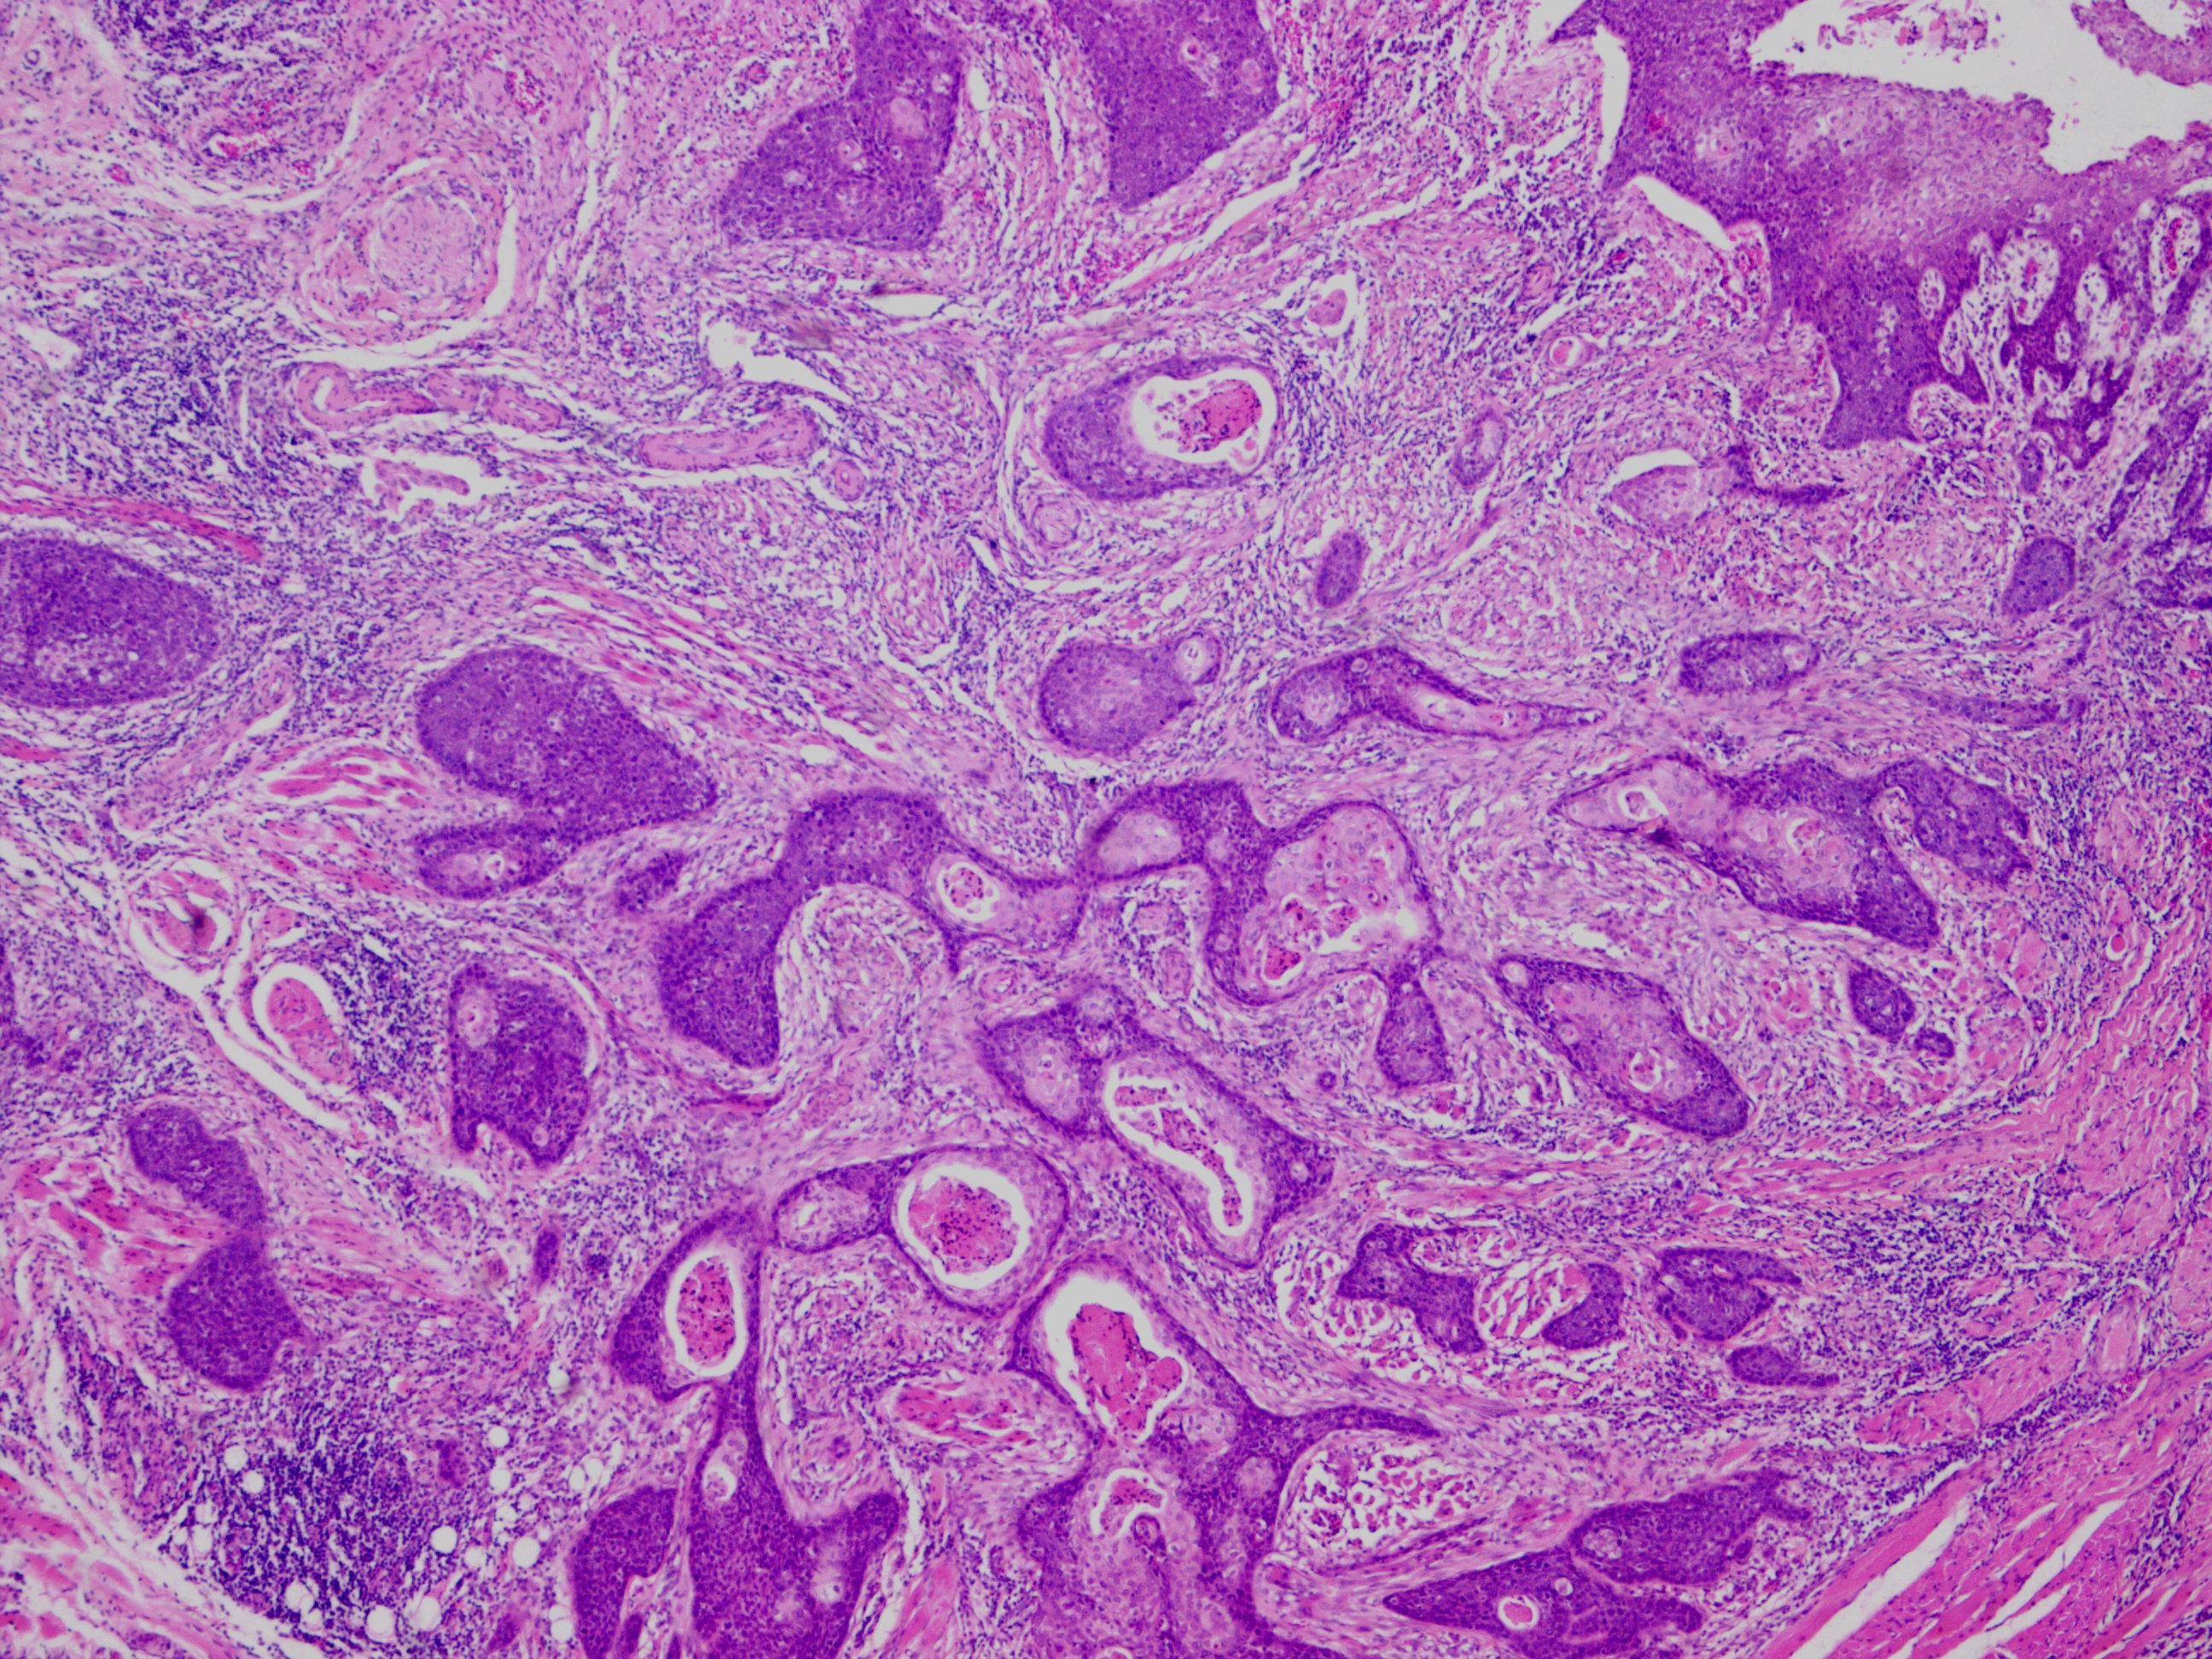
Figure 1. H&E, original magnification ×40.
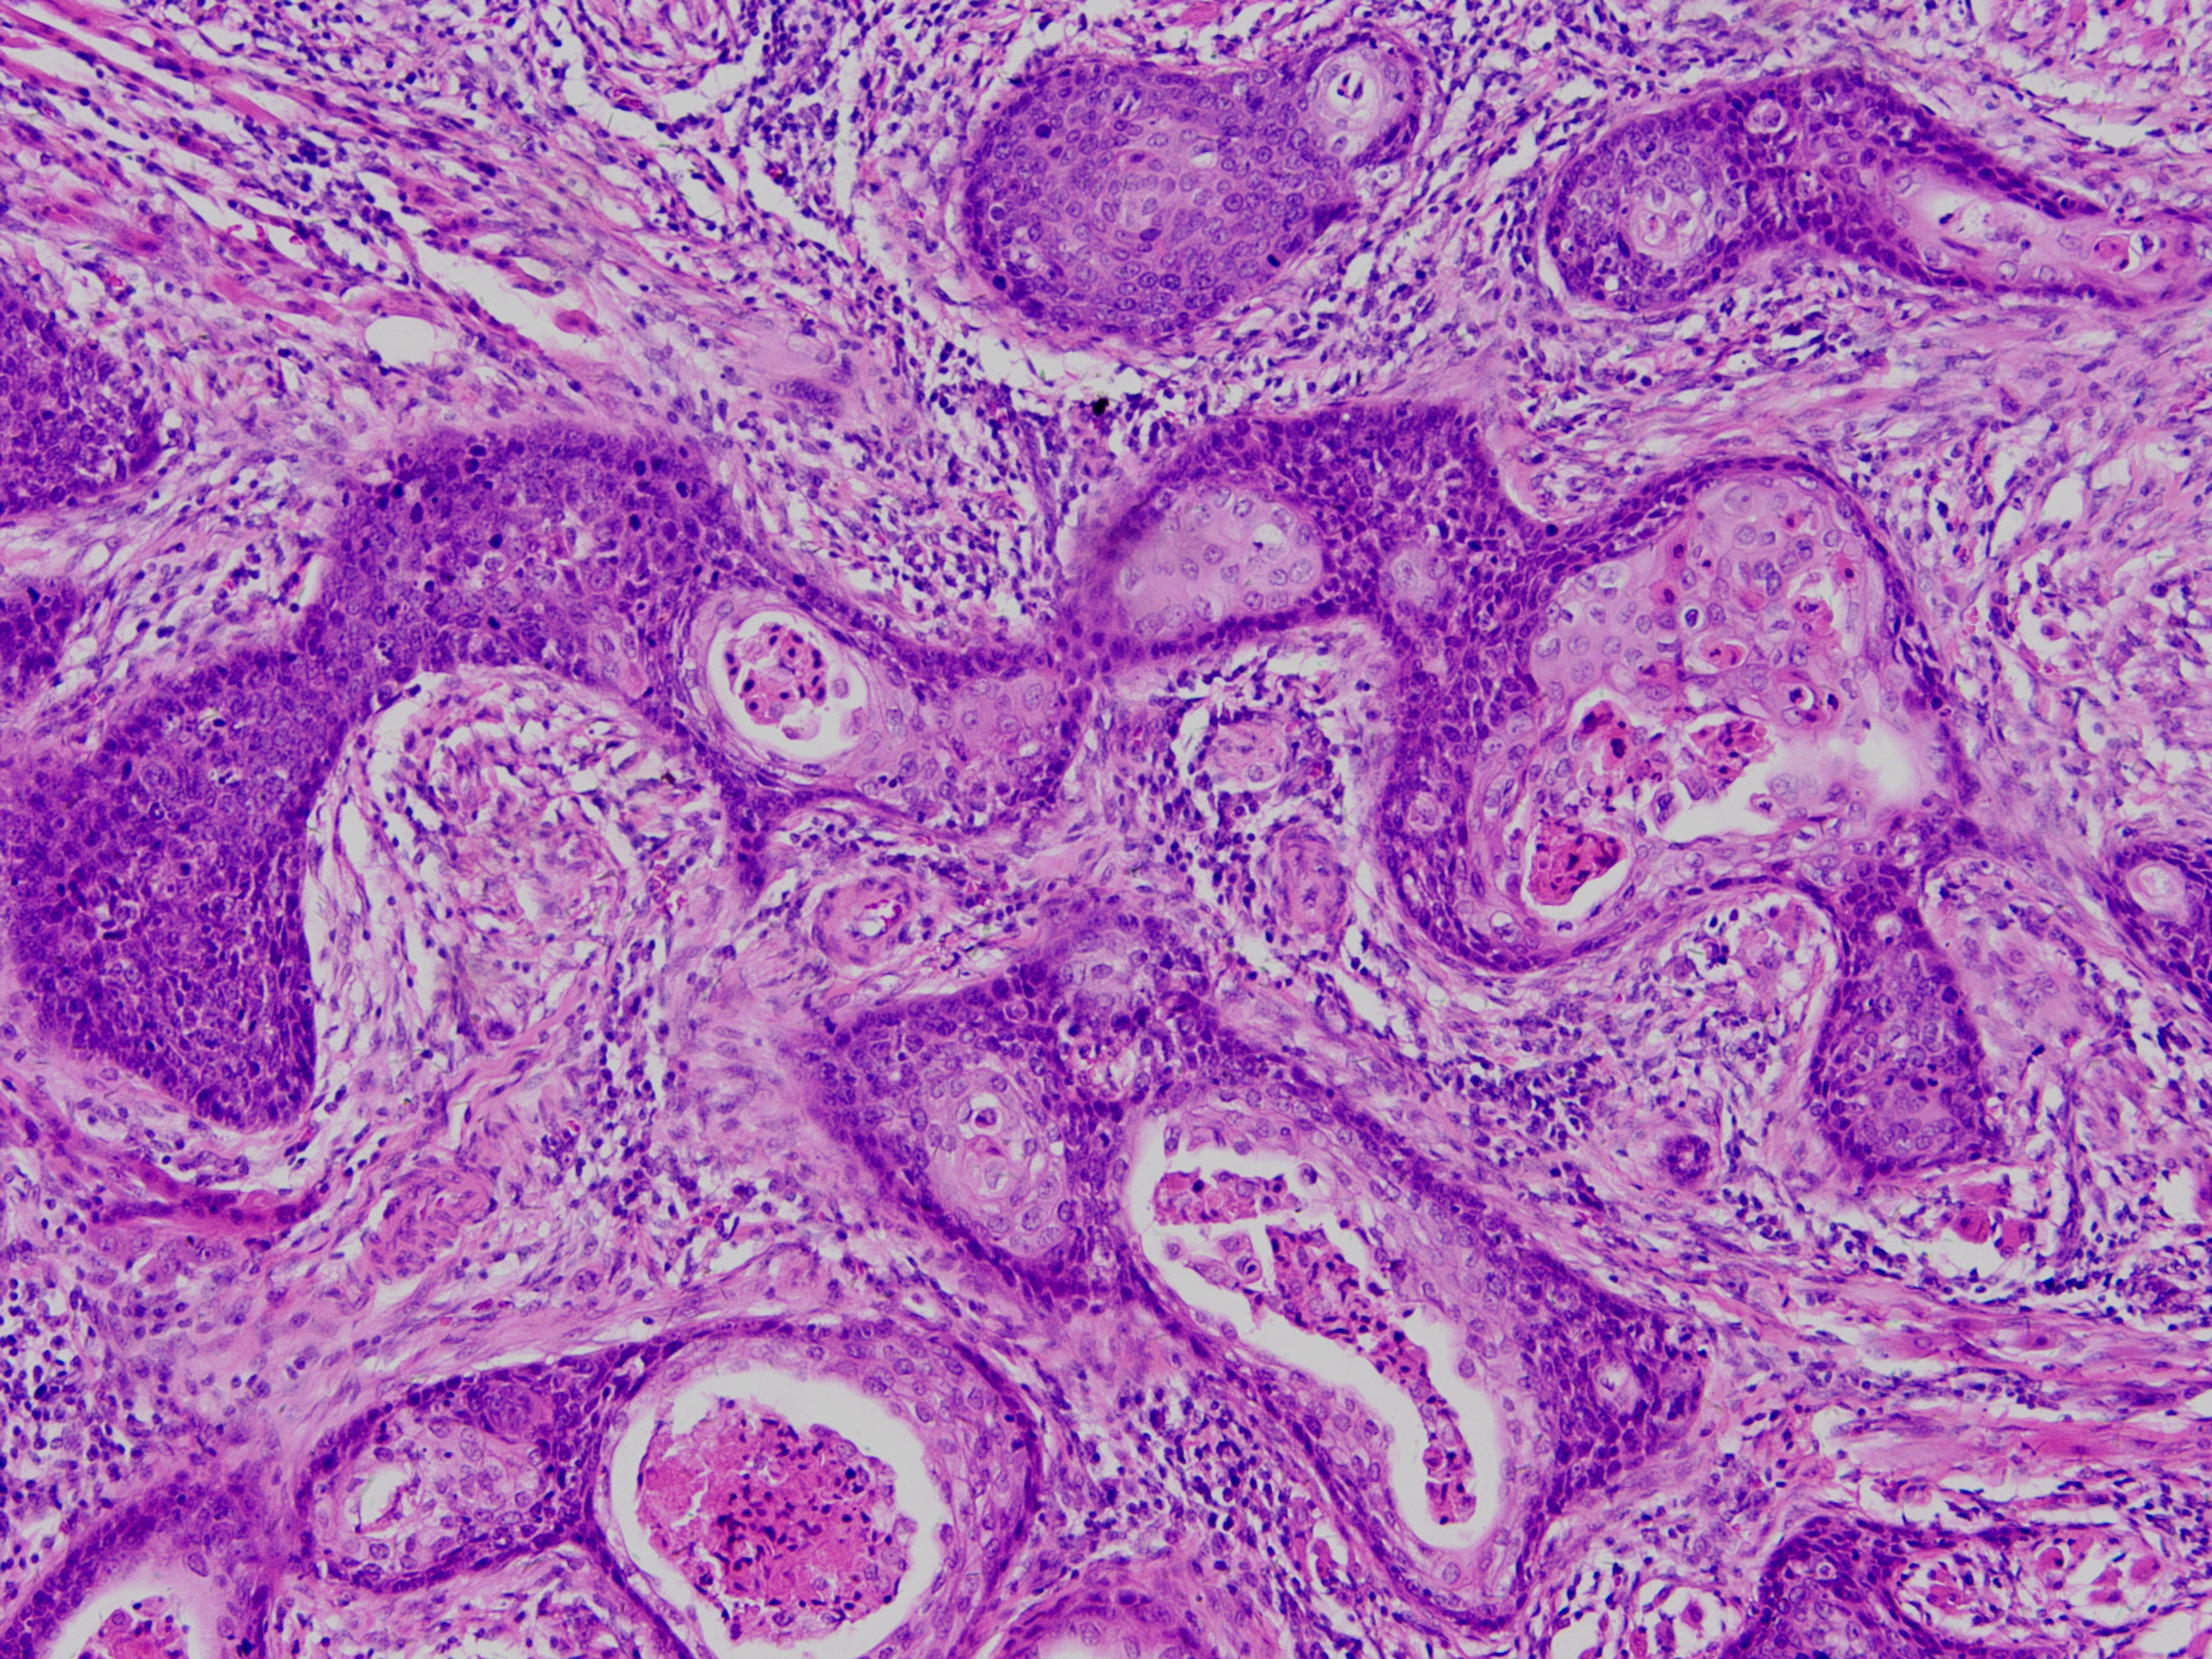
Figure 2. H&E, original magnification ×100.
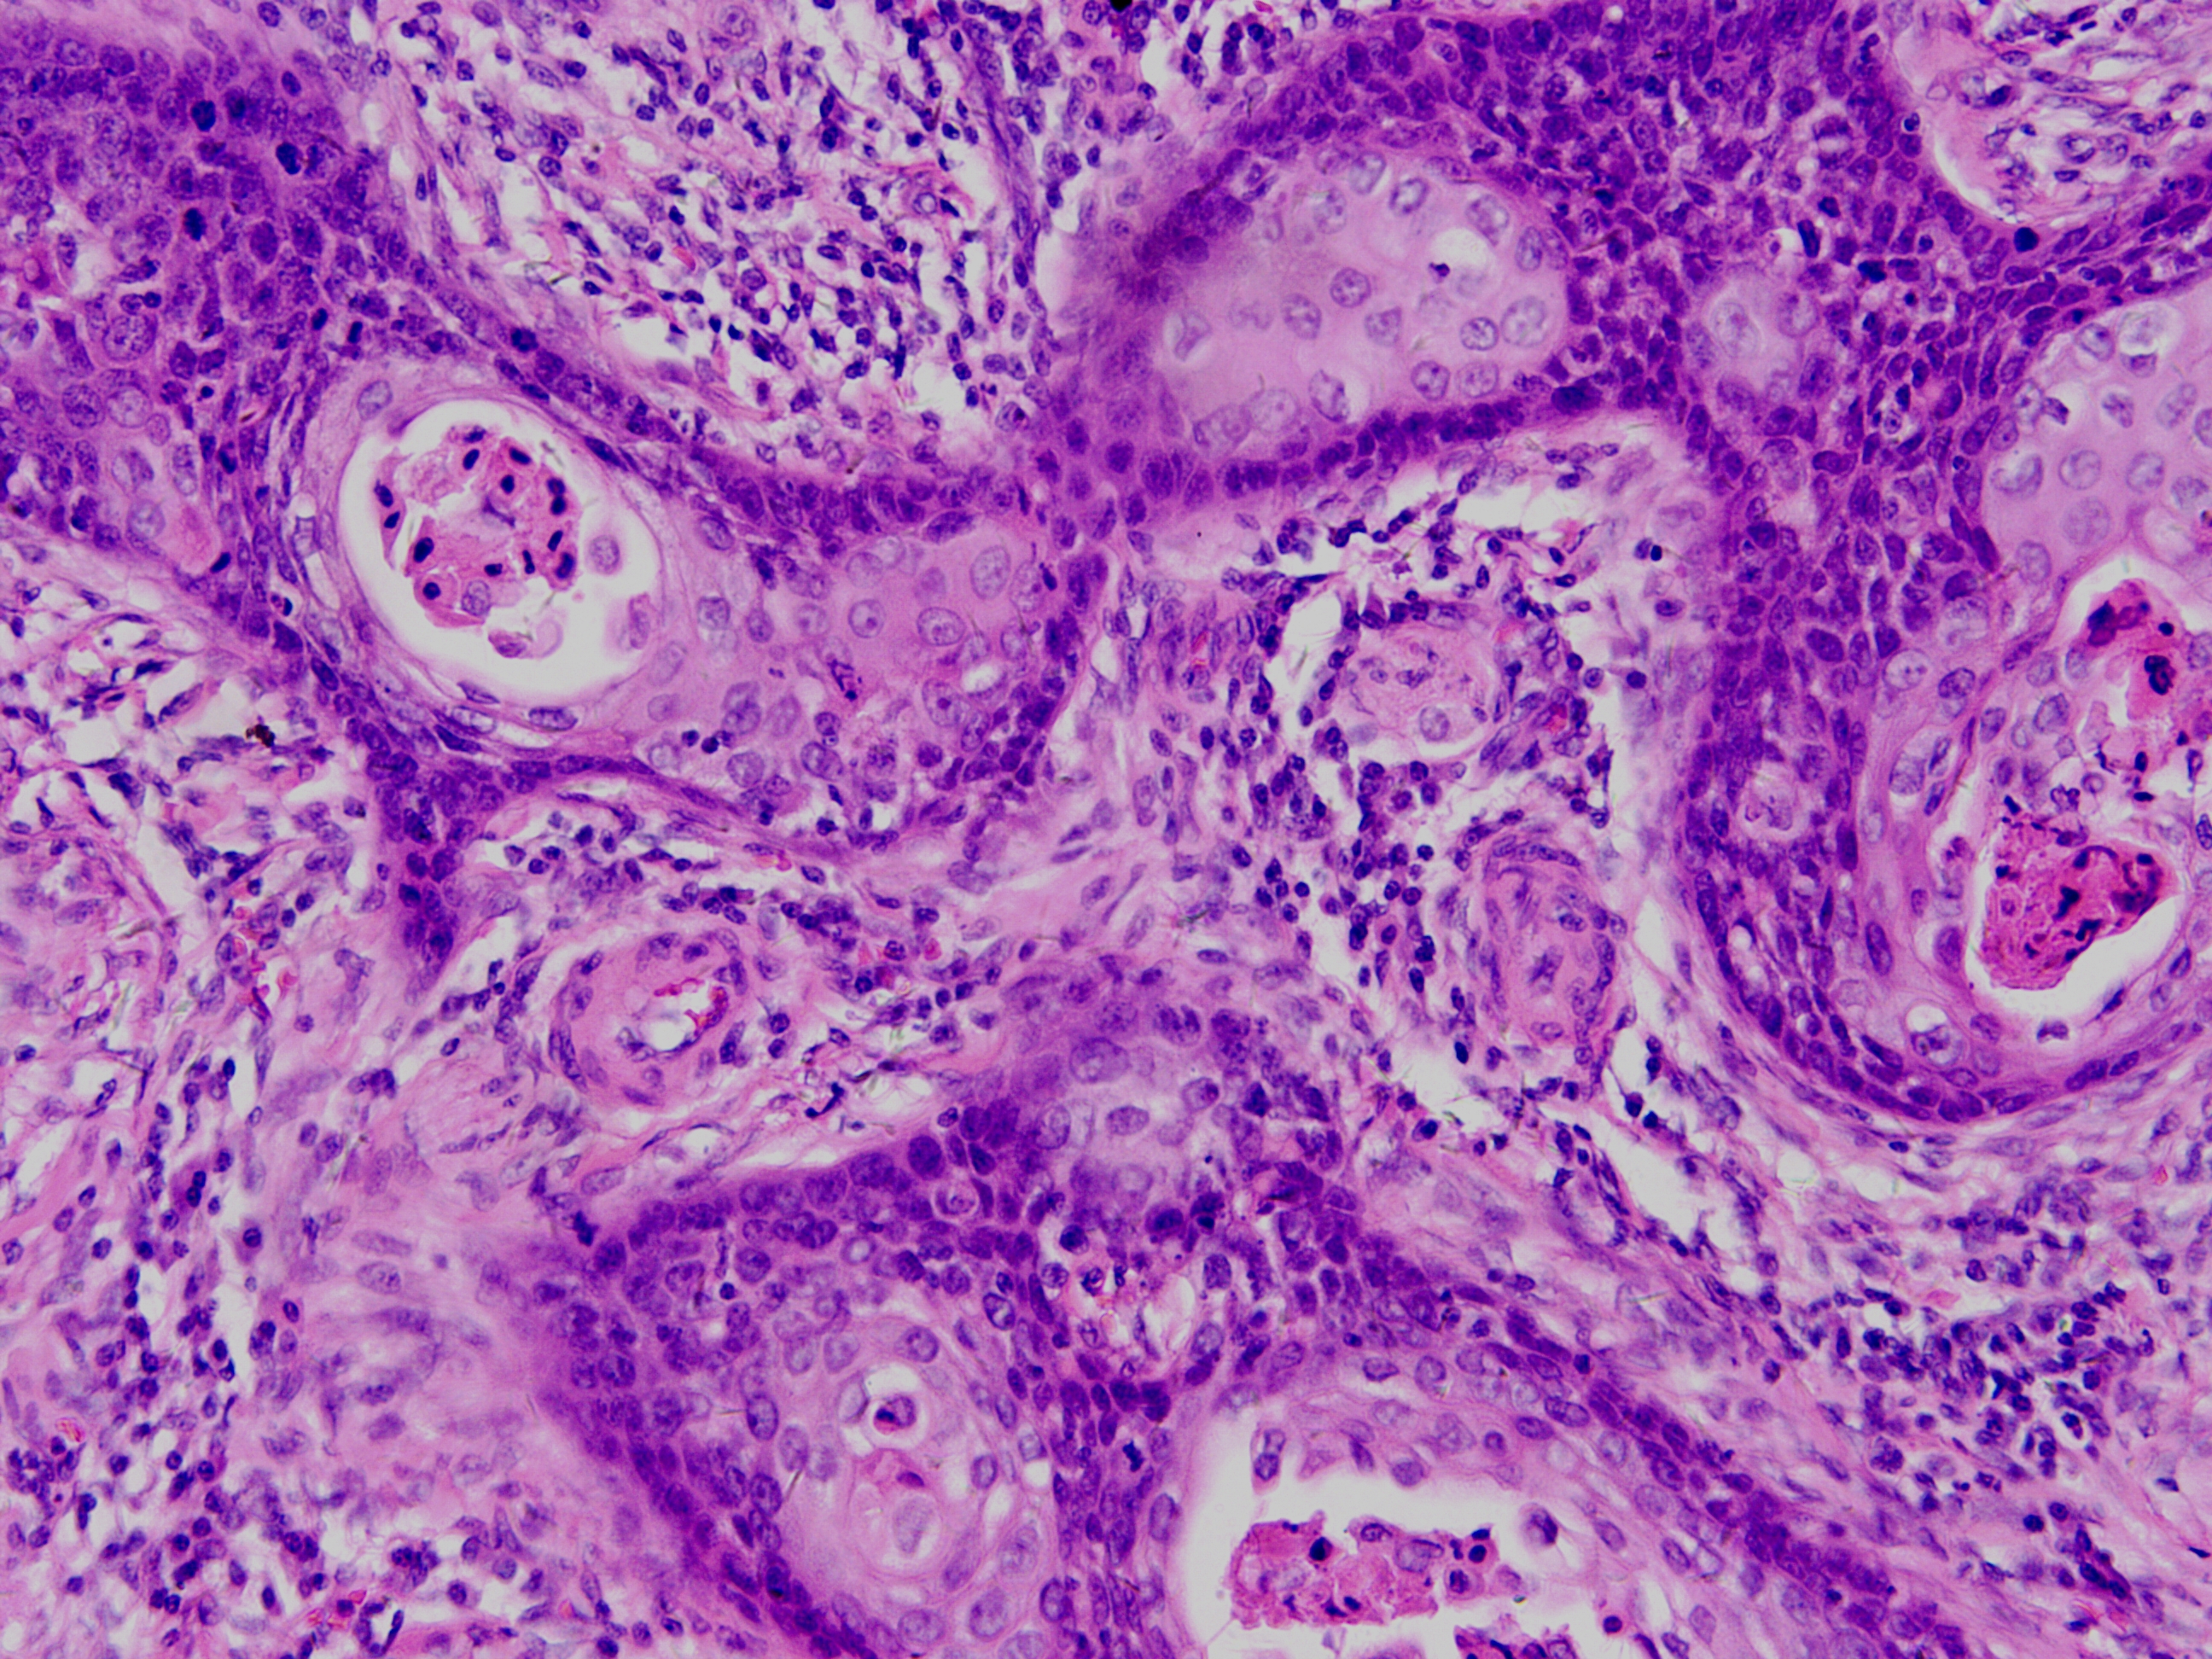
Figure 3. H&E, original magnification ×200.
Histology of a lesion of the tongue (H&E). The pathologist photographed the center of the lesion.
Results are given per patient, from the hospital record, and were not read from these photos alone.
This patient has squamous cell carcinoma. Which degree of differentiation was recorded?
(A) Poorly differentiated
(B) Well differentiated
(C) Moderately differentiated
Poorly differentiated (option A).
The record also documents lymph node metastasis. The record does not list vascular invasion or perineural invasion (PNI). The resection margin was recorded as clear of tumor.